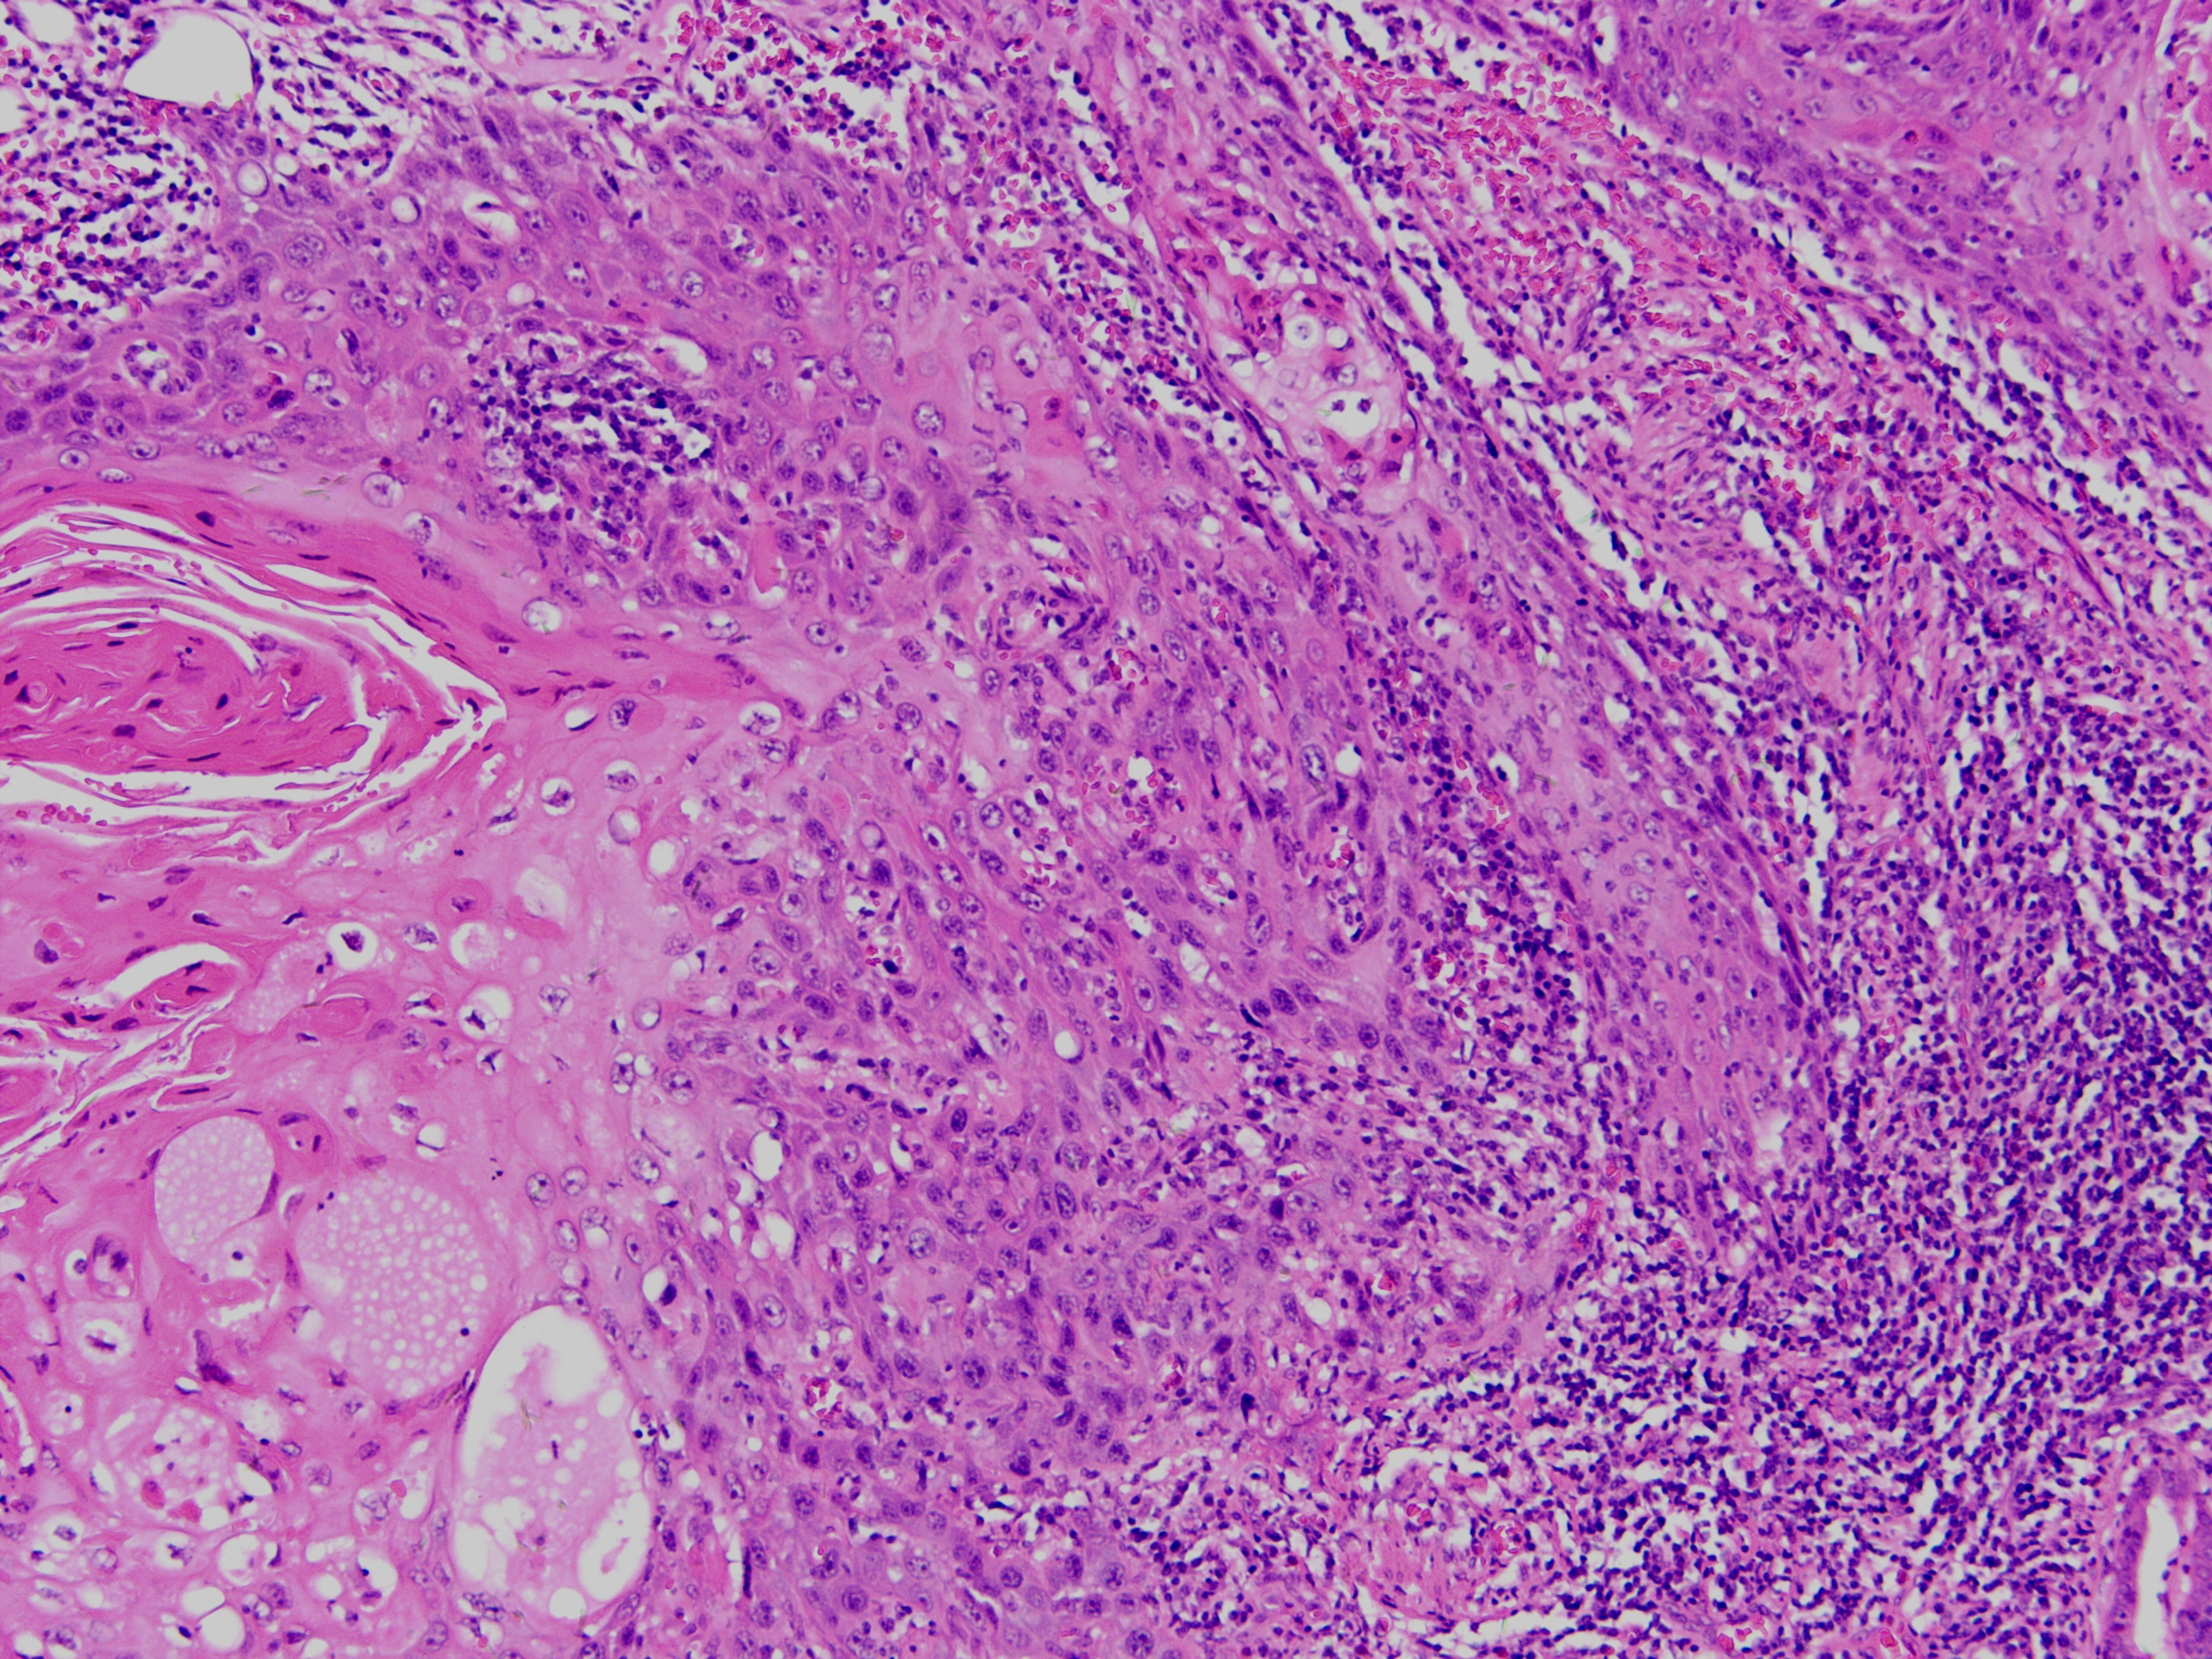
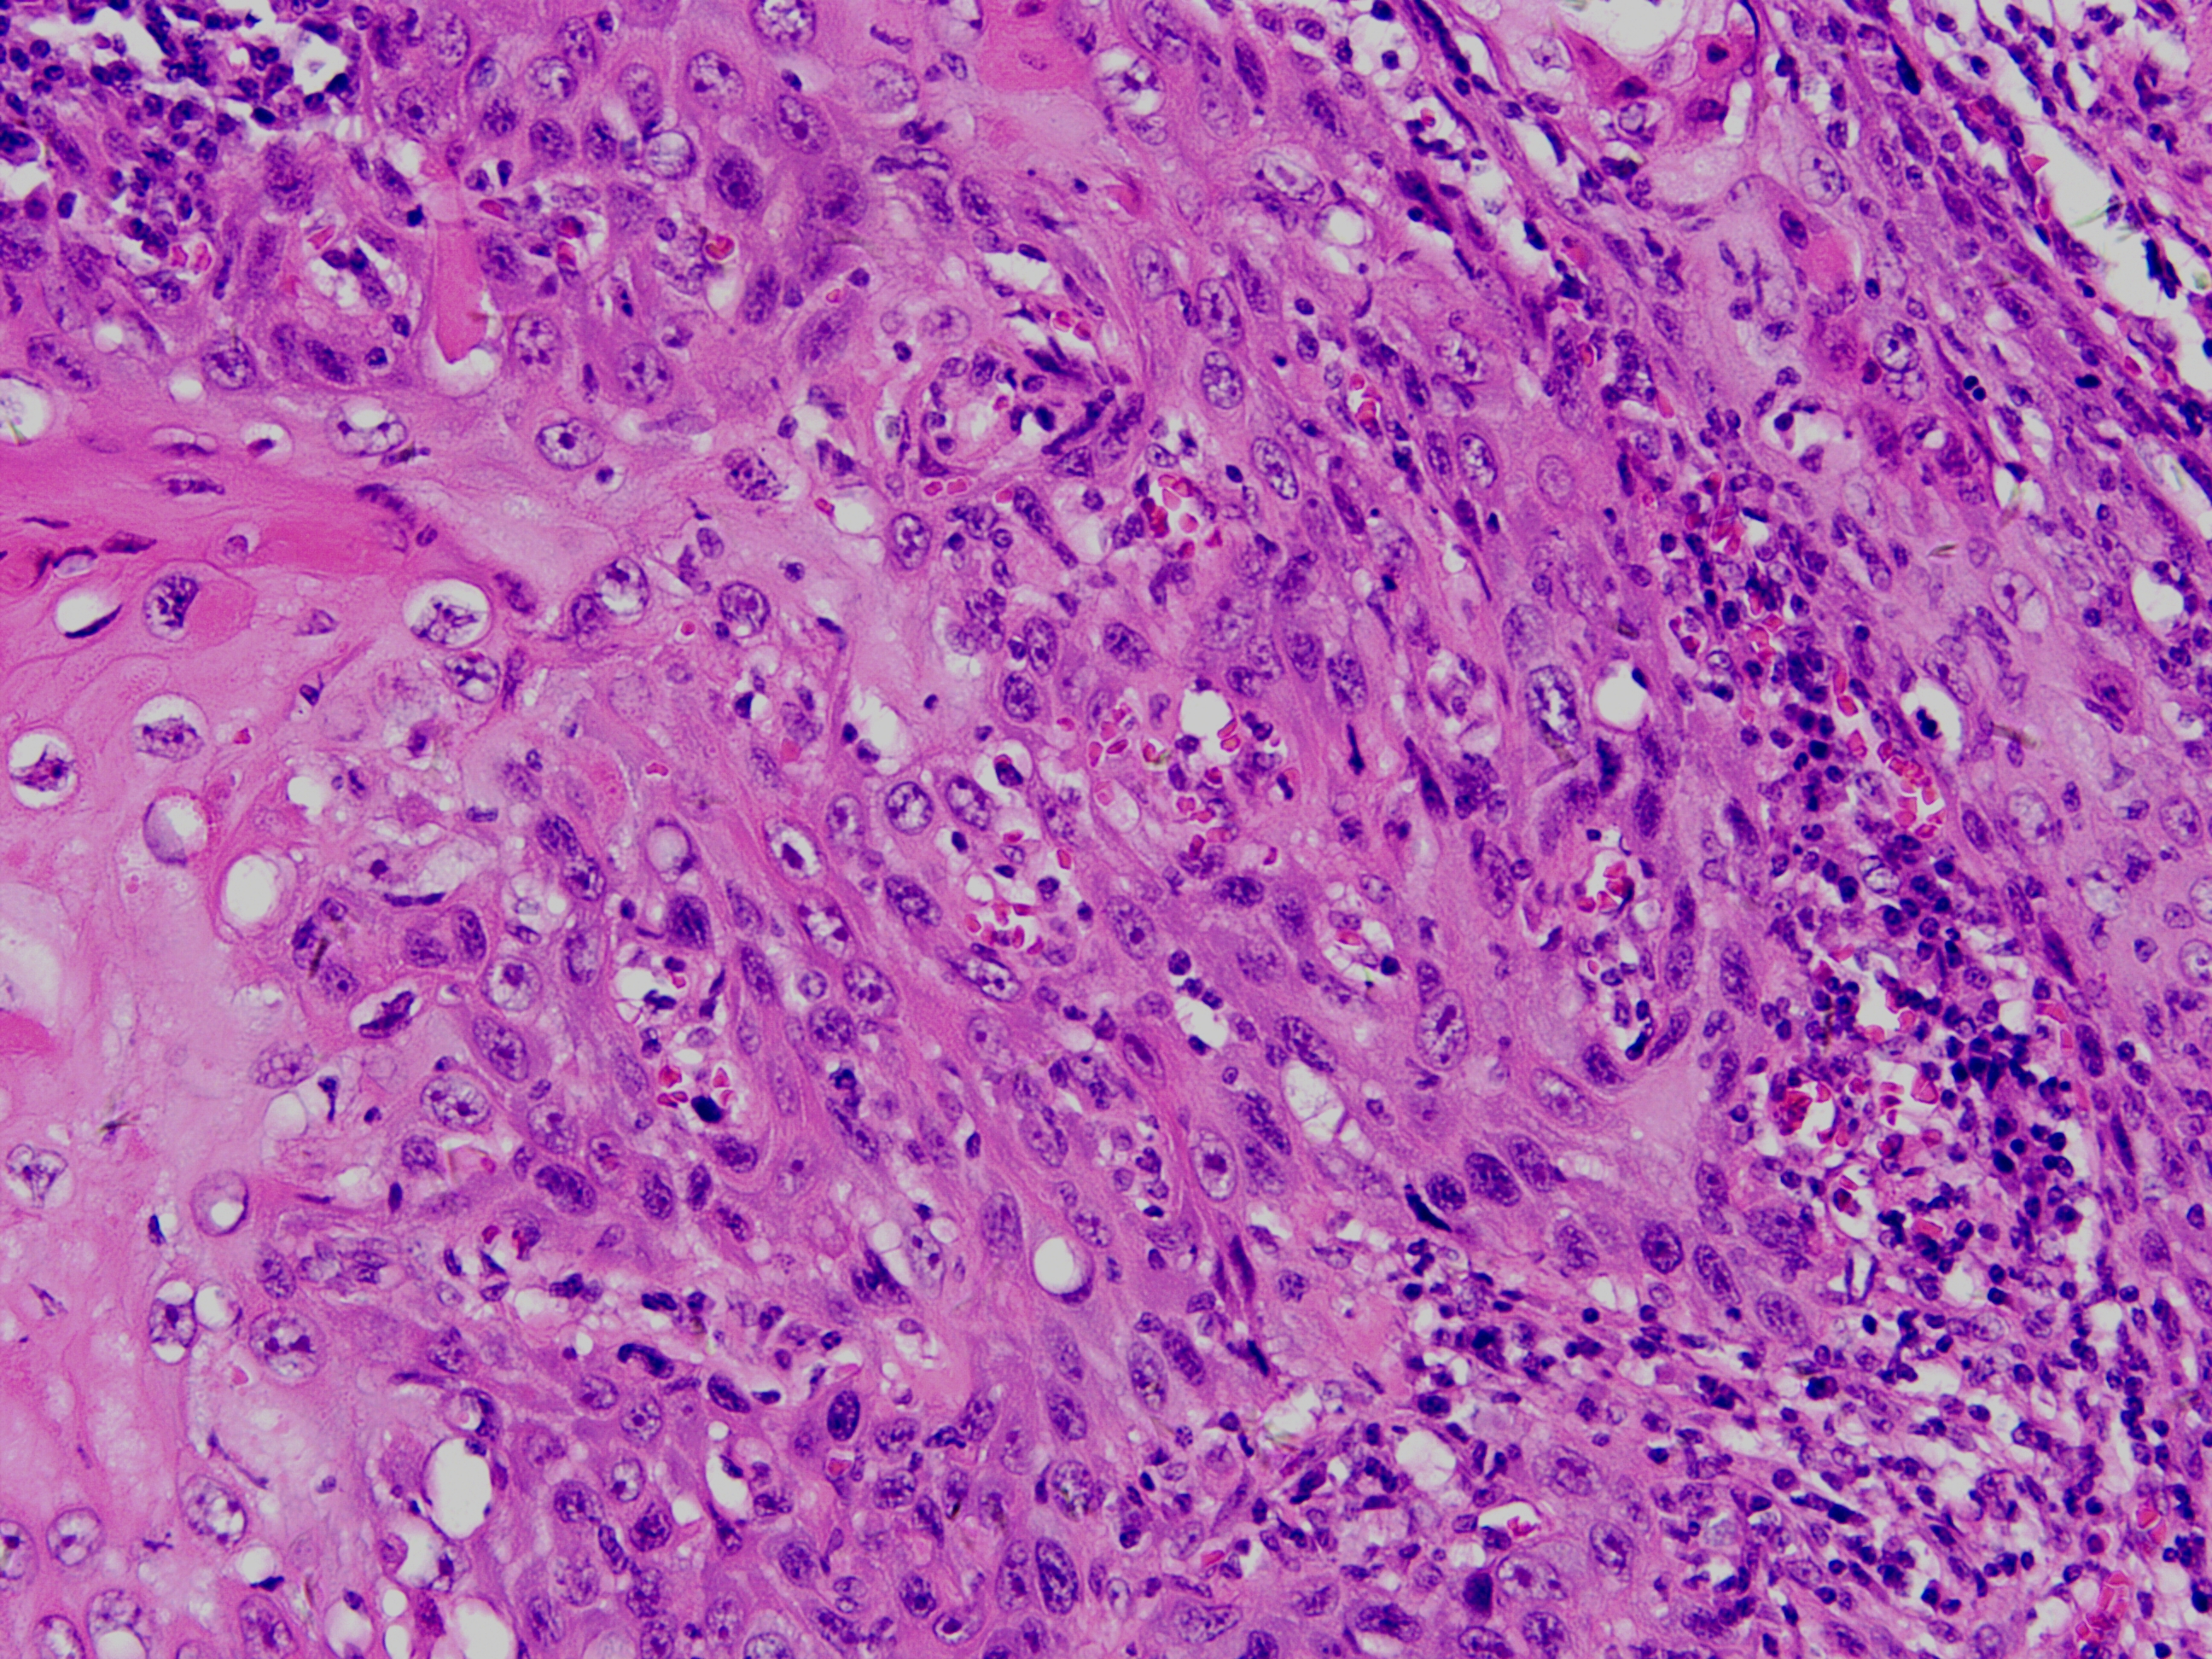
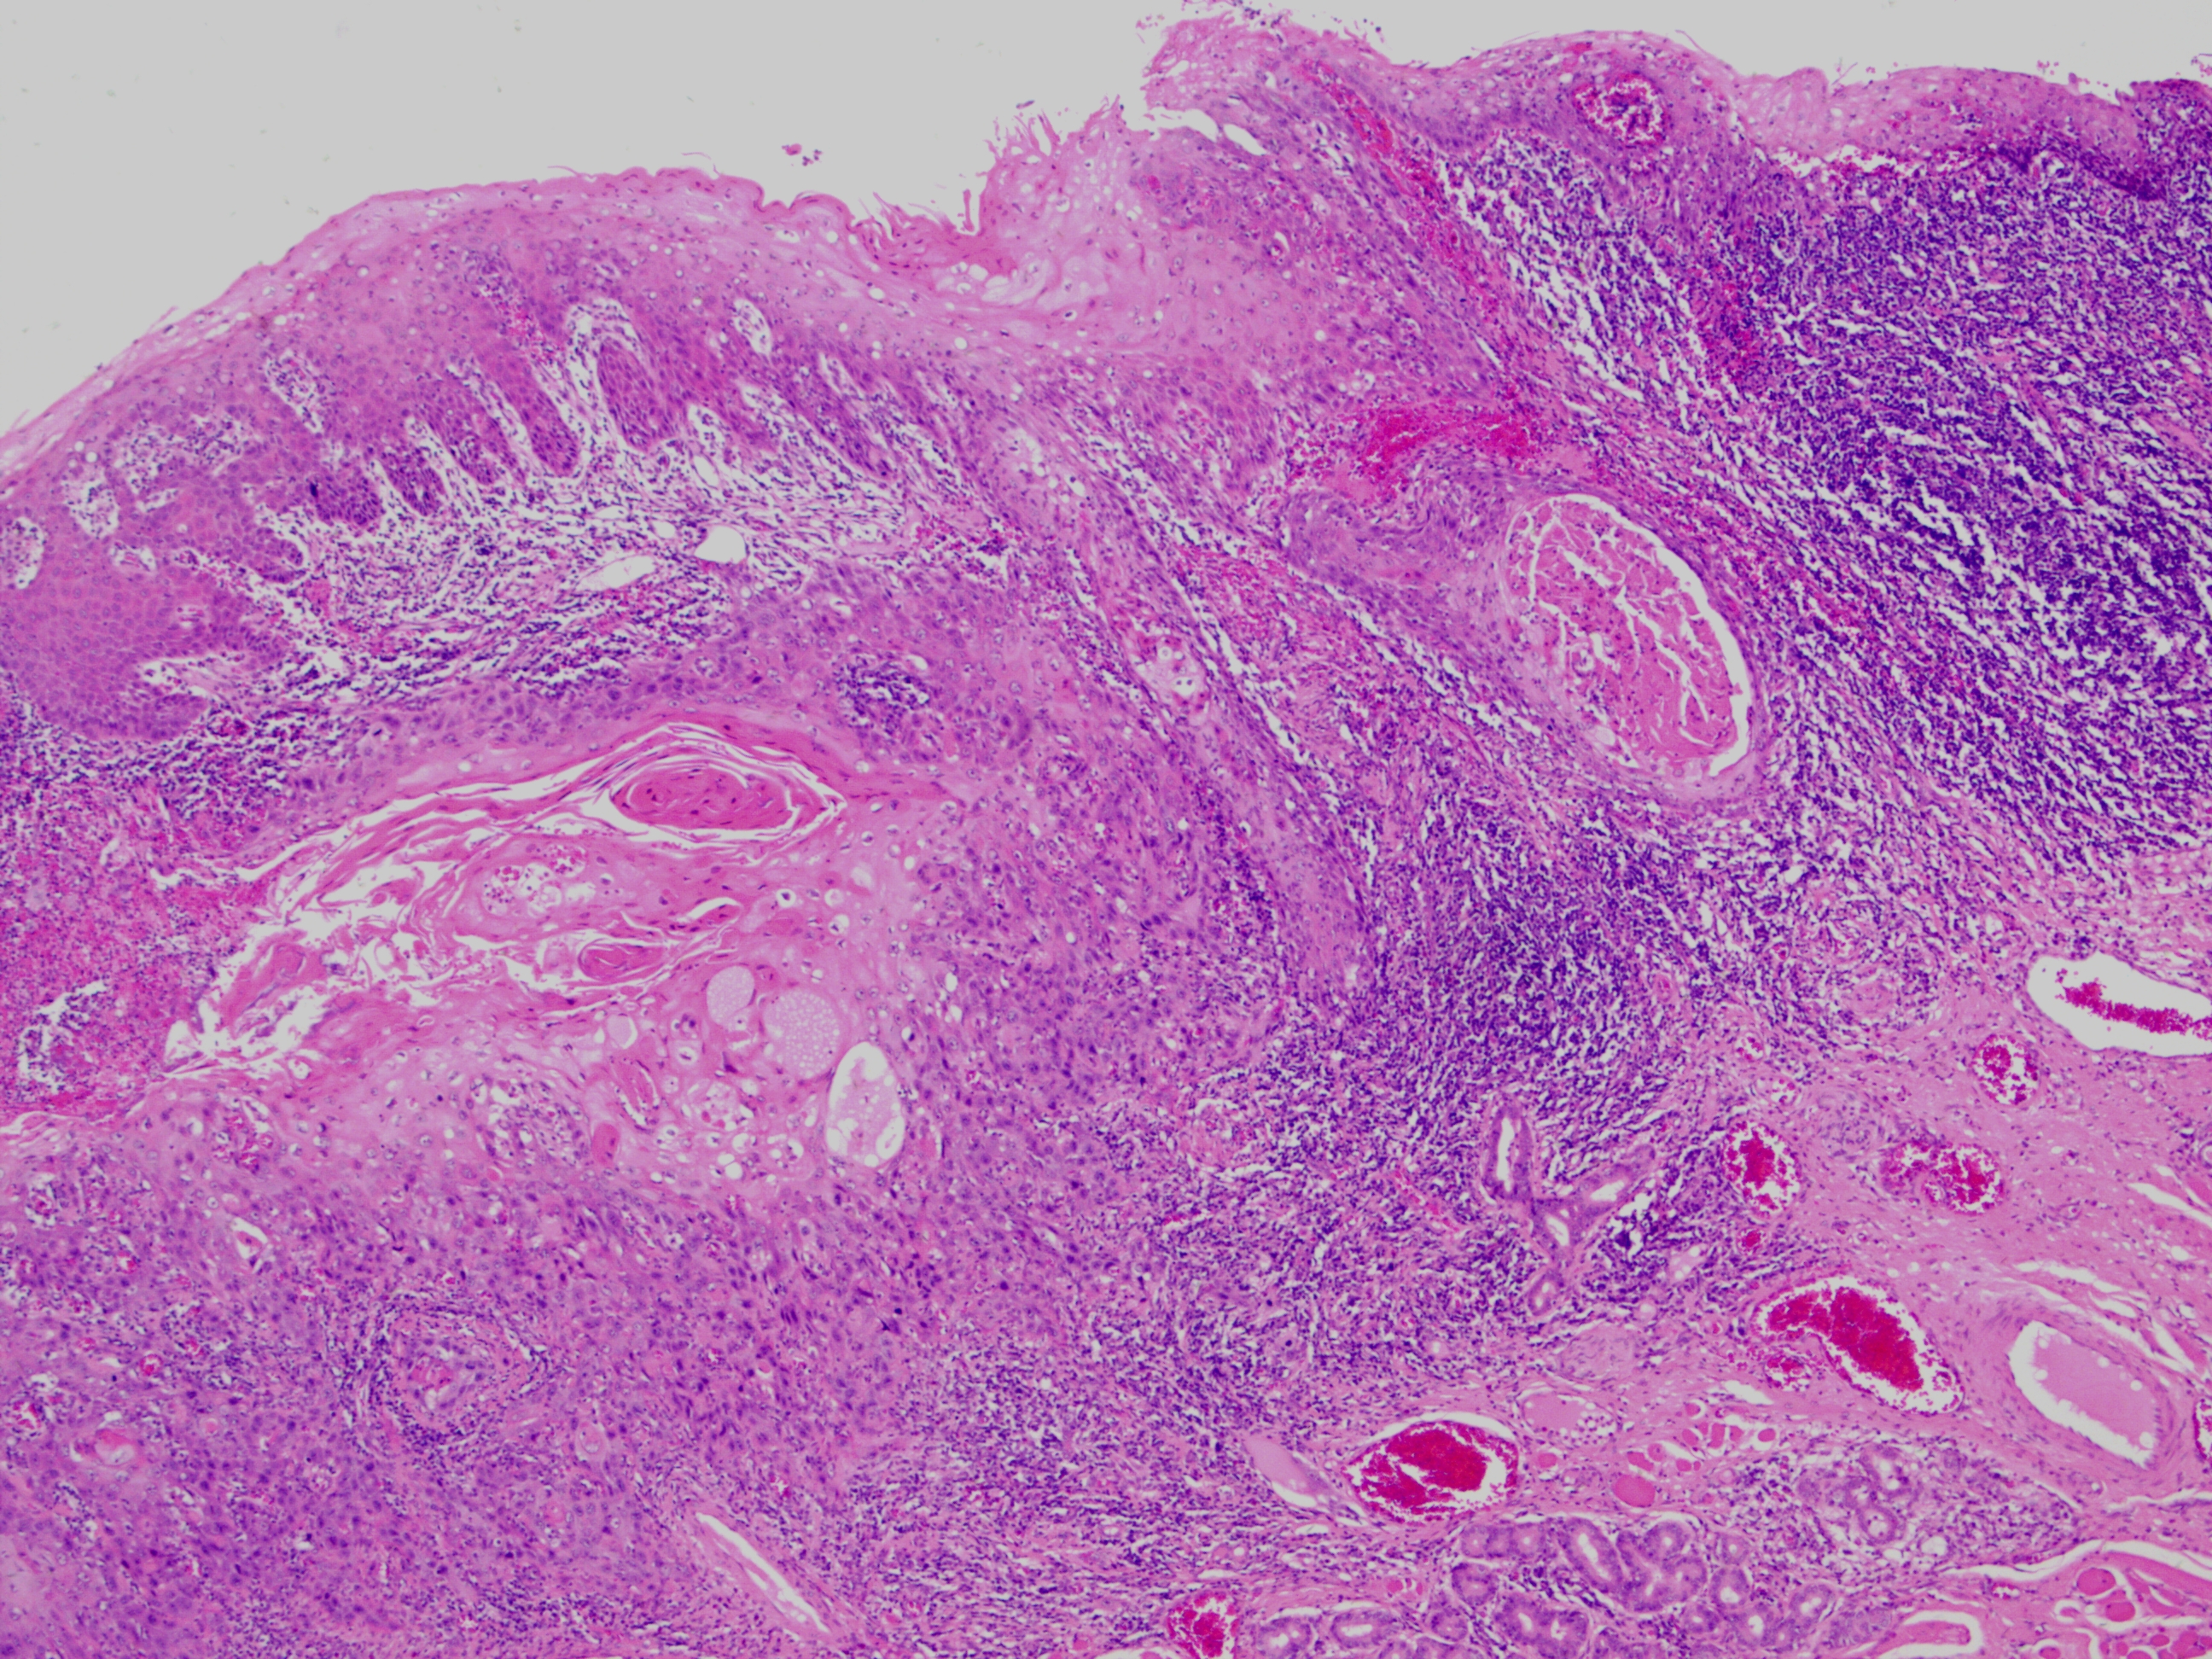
H&E section from the gingiva or jaw showing the lesion using 10x, 20x and 4x objectives, in that order.
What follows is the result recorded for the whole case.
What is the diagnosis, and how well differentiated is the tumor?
Oral squamous cell carcinoma, well differentiated.